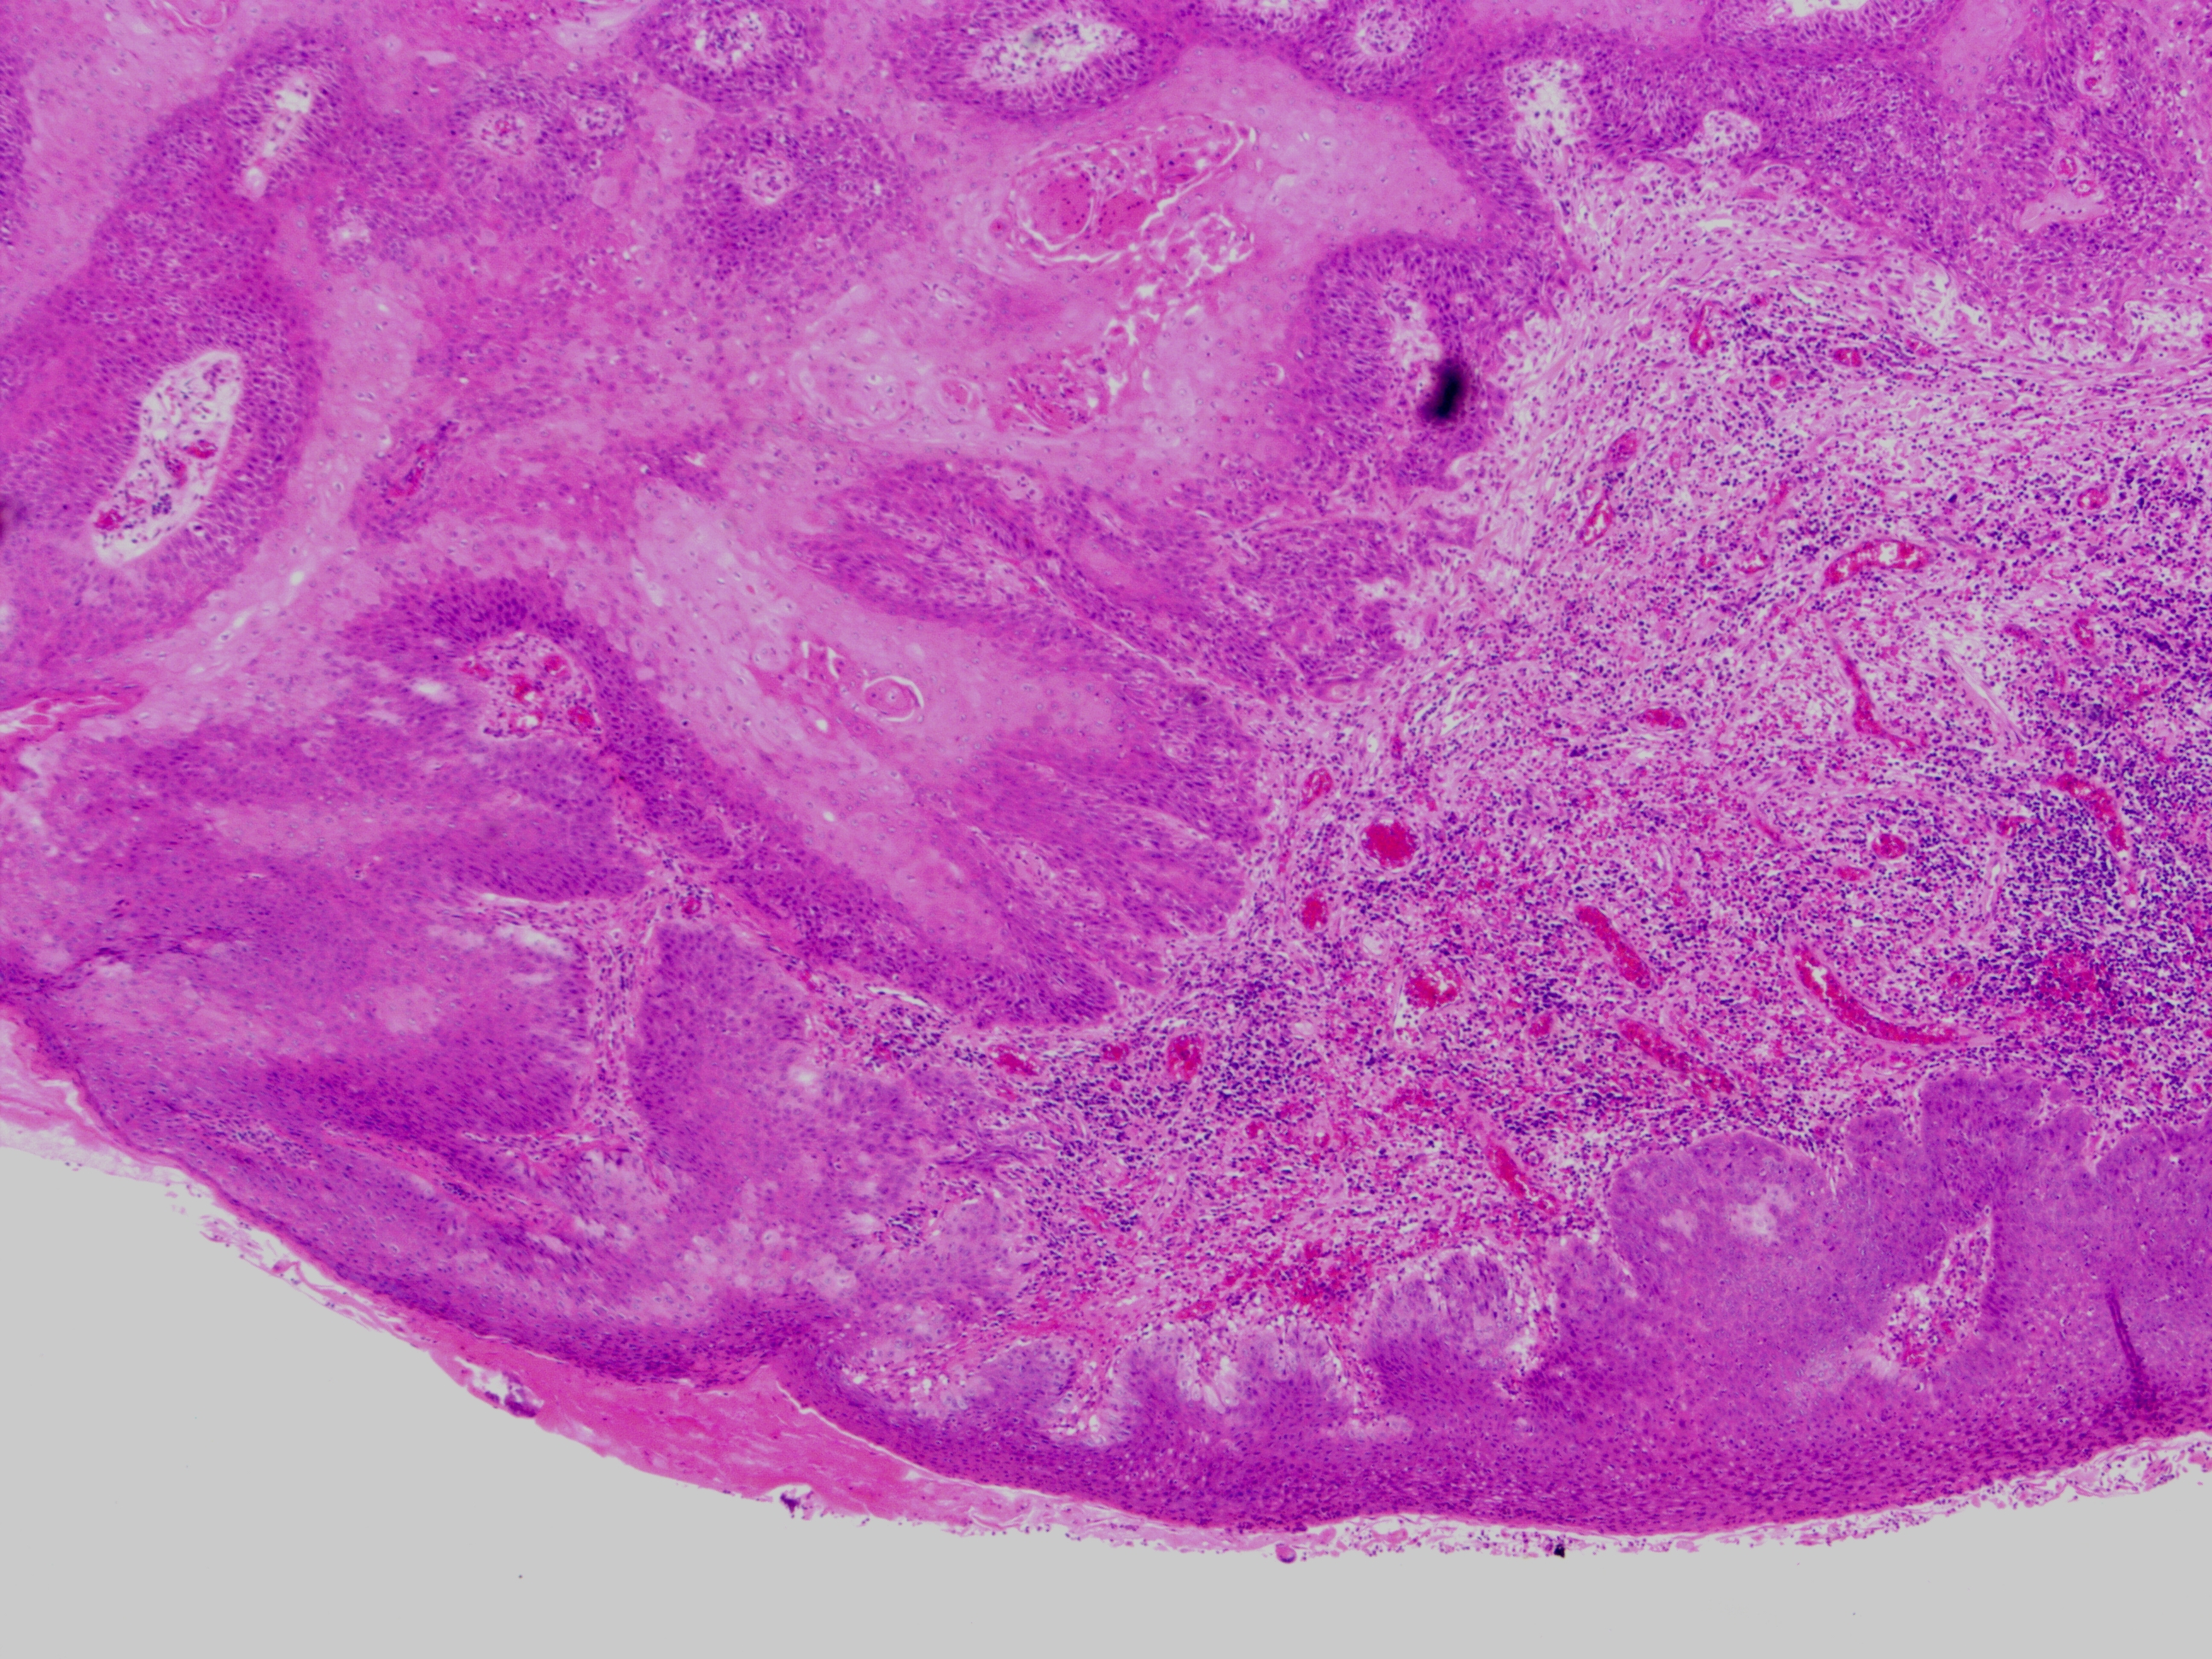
Figure 1. H&E, 4× objective.
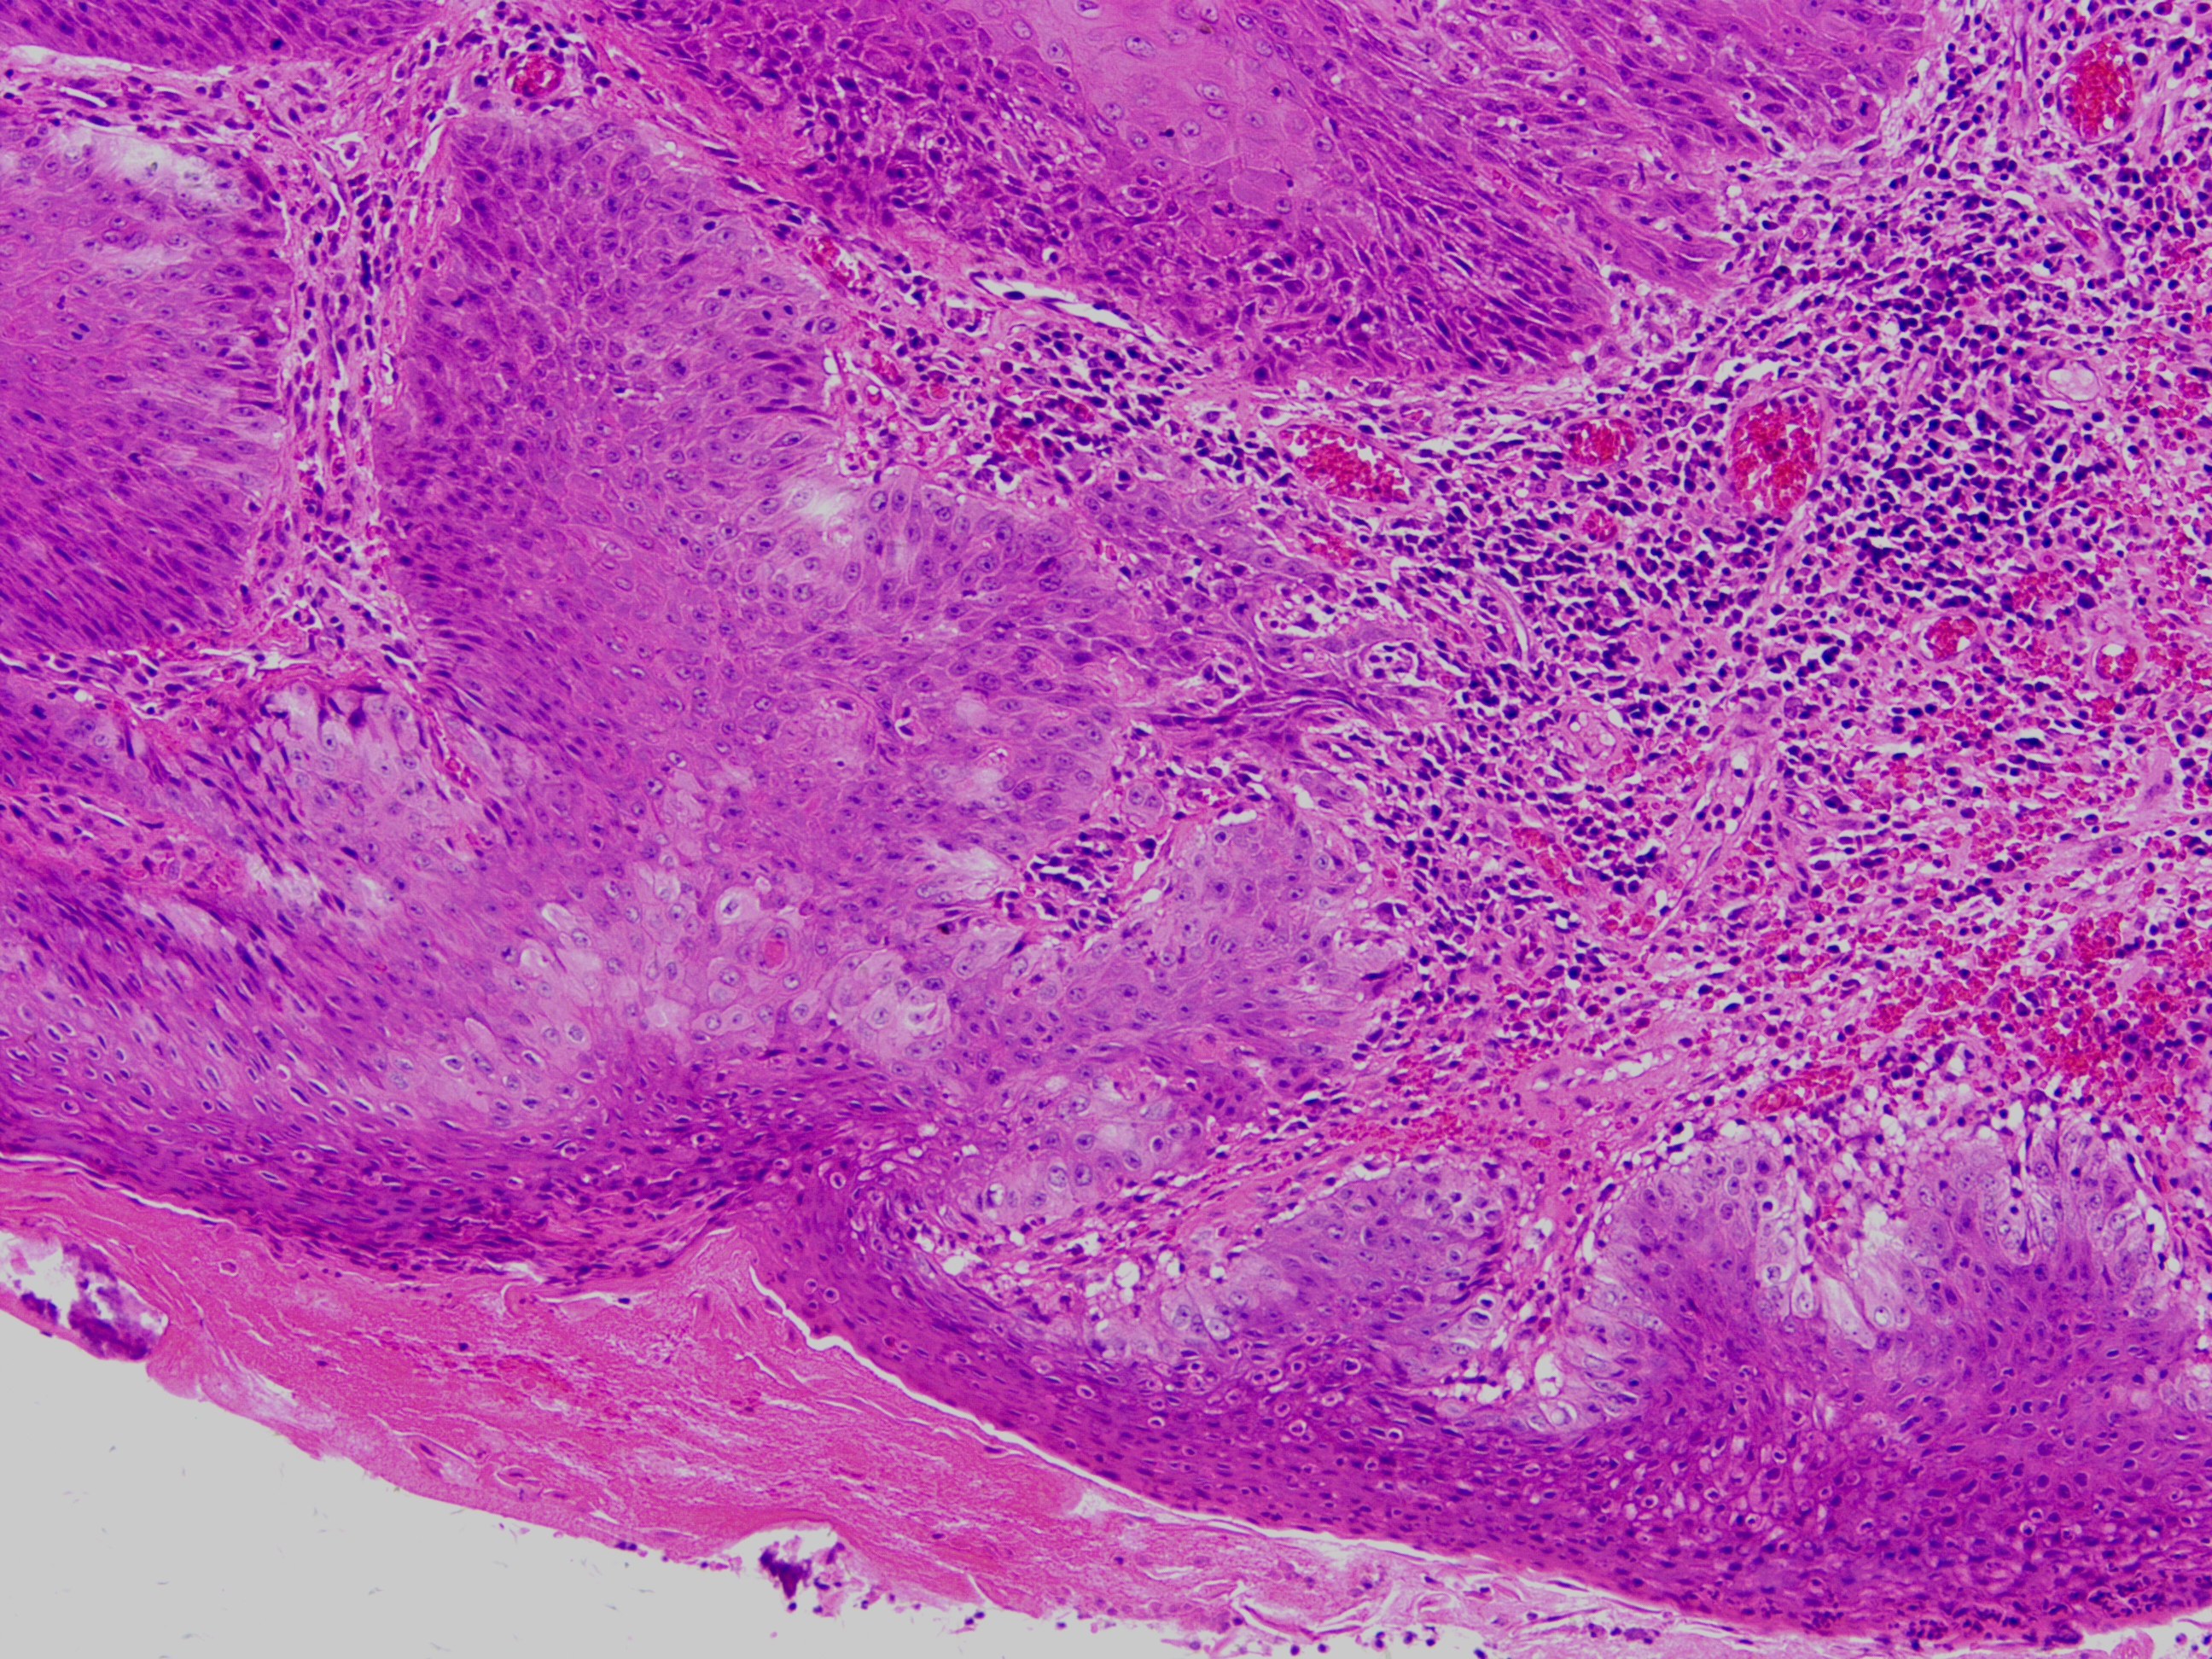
Figure 2. H&E, 10× objective.
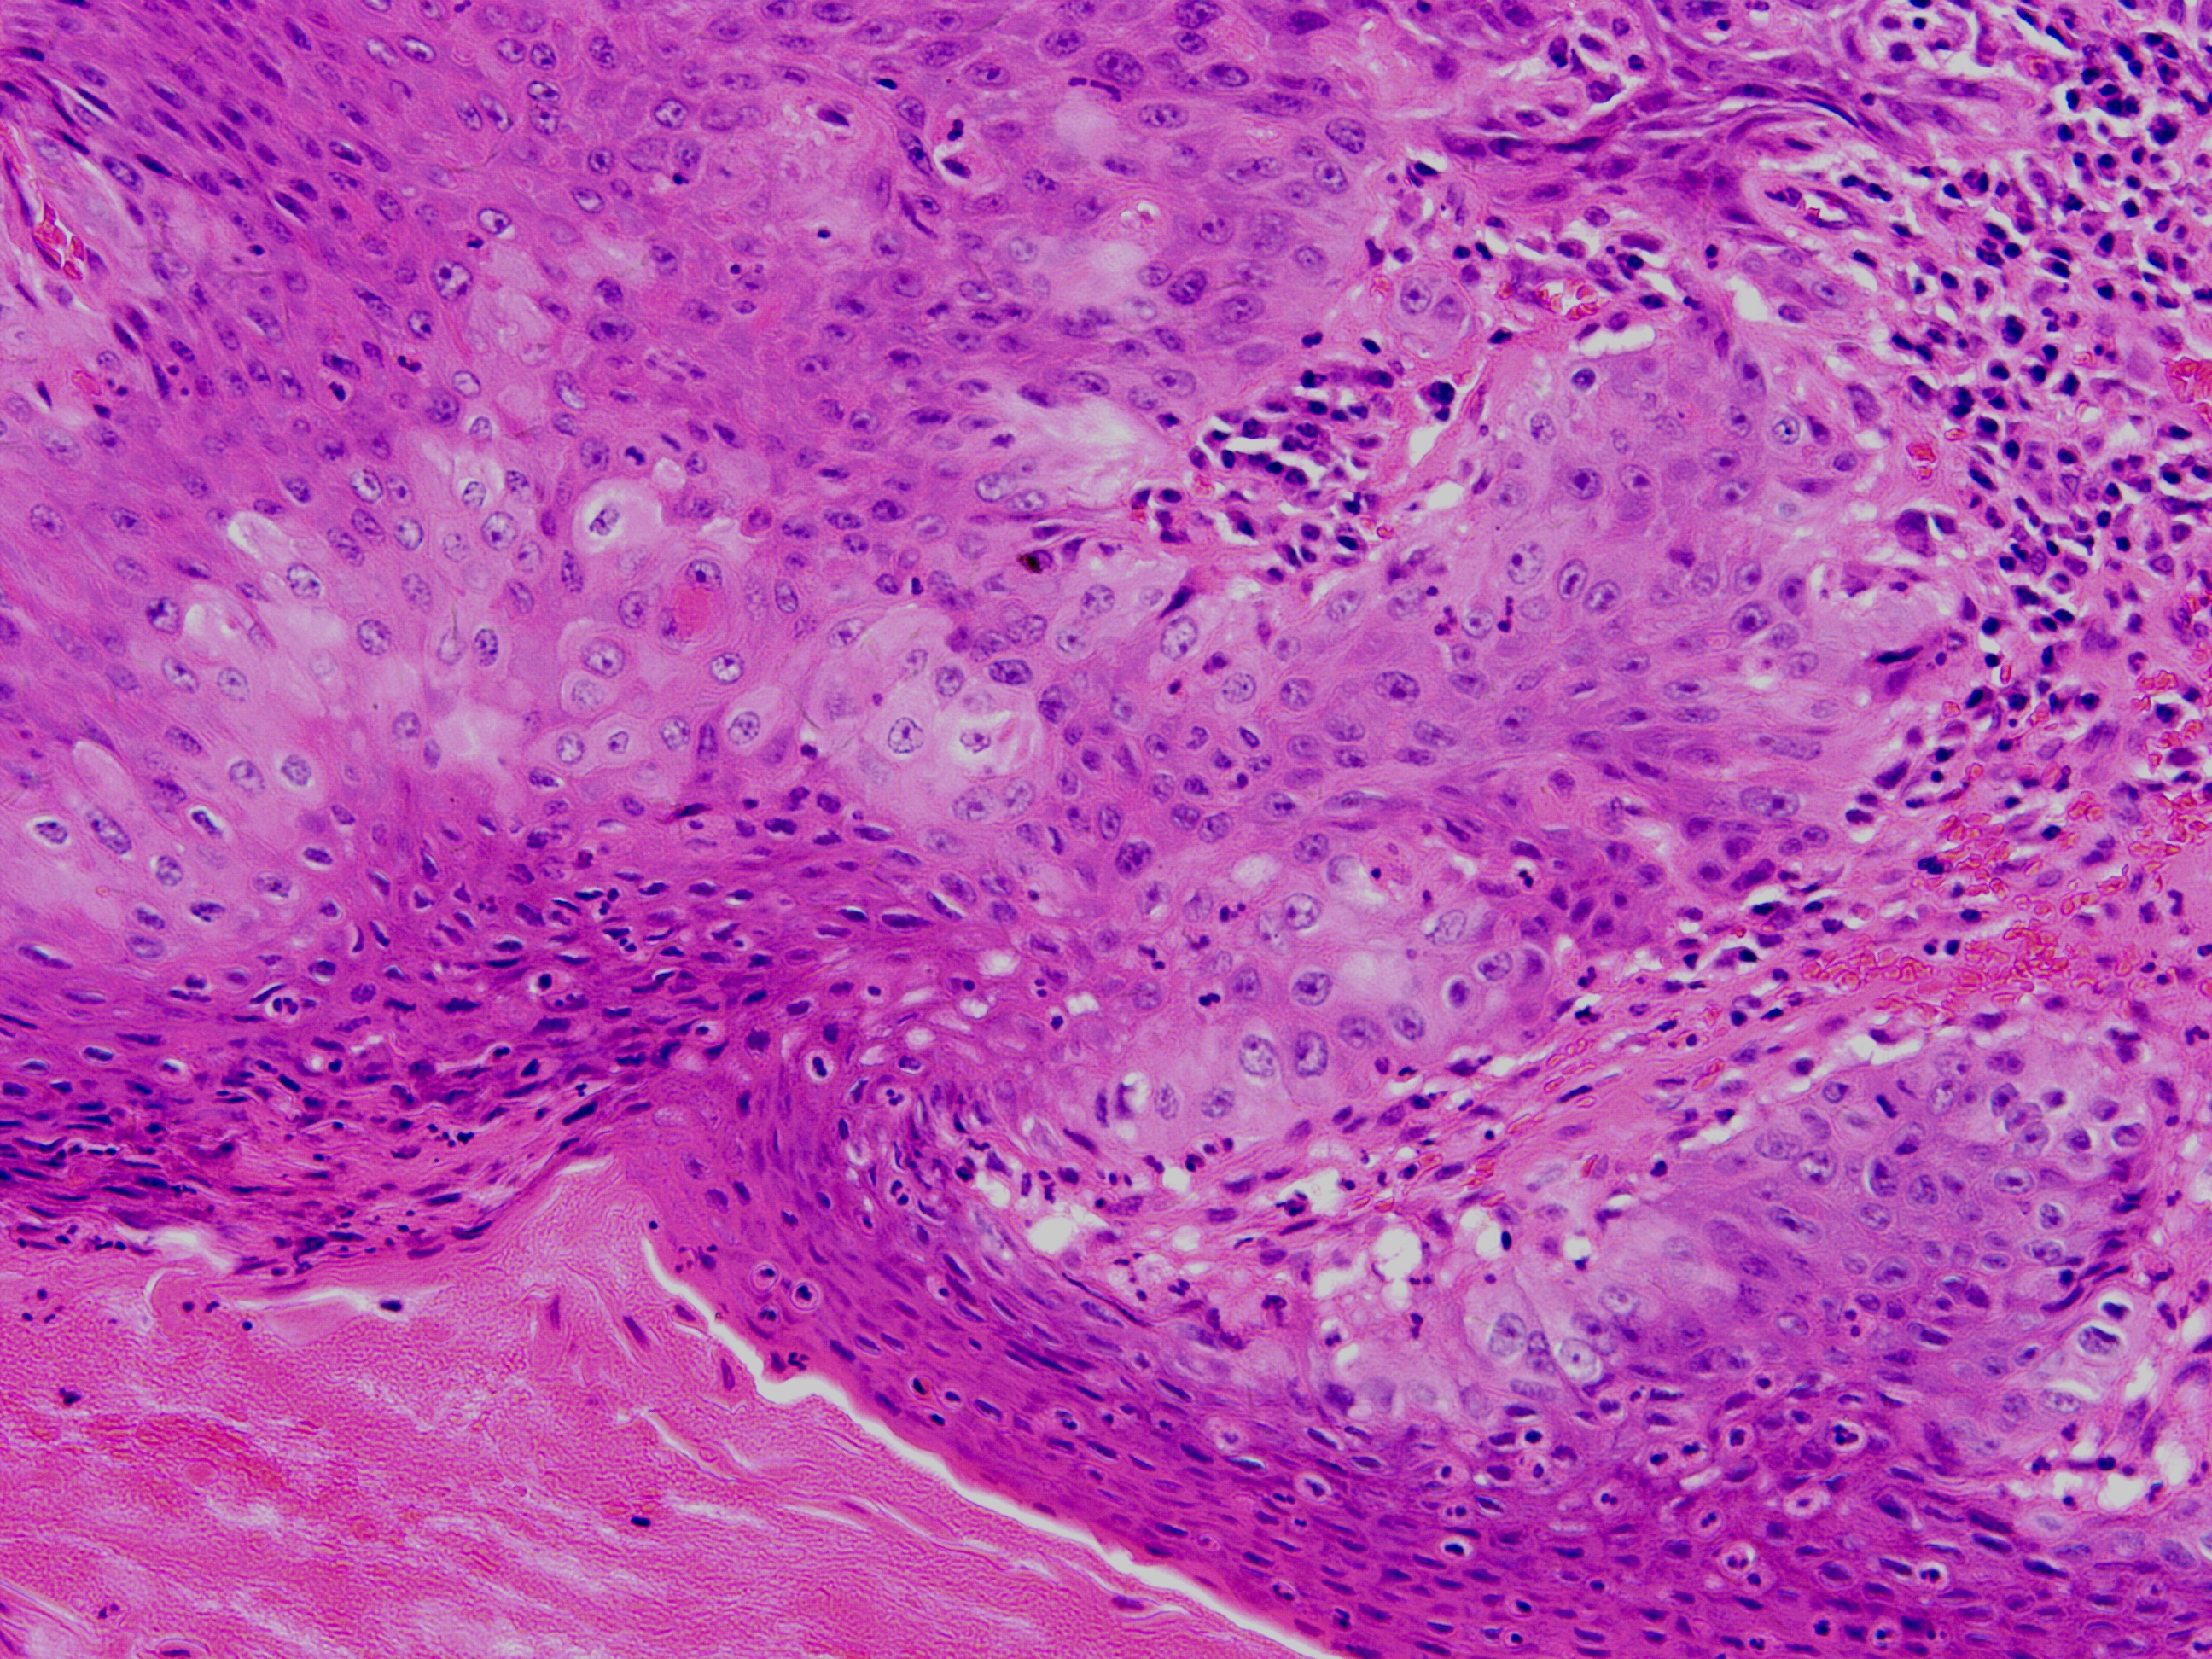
Figure 3. H&E, 20× objective.
Three microscope photos: a lesion removed from the gingiva or jaw, stained with H&E, showing the lesion.
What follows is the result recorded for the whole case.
The recorded diagnosis is well differentiated oral squamous cell carcinoma.